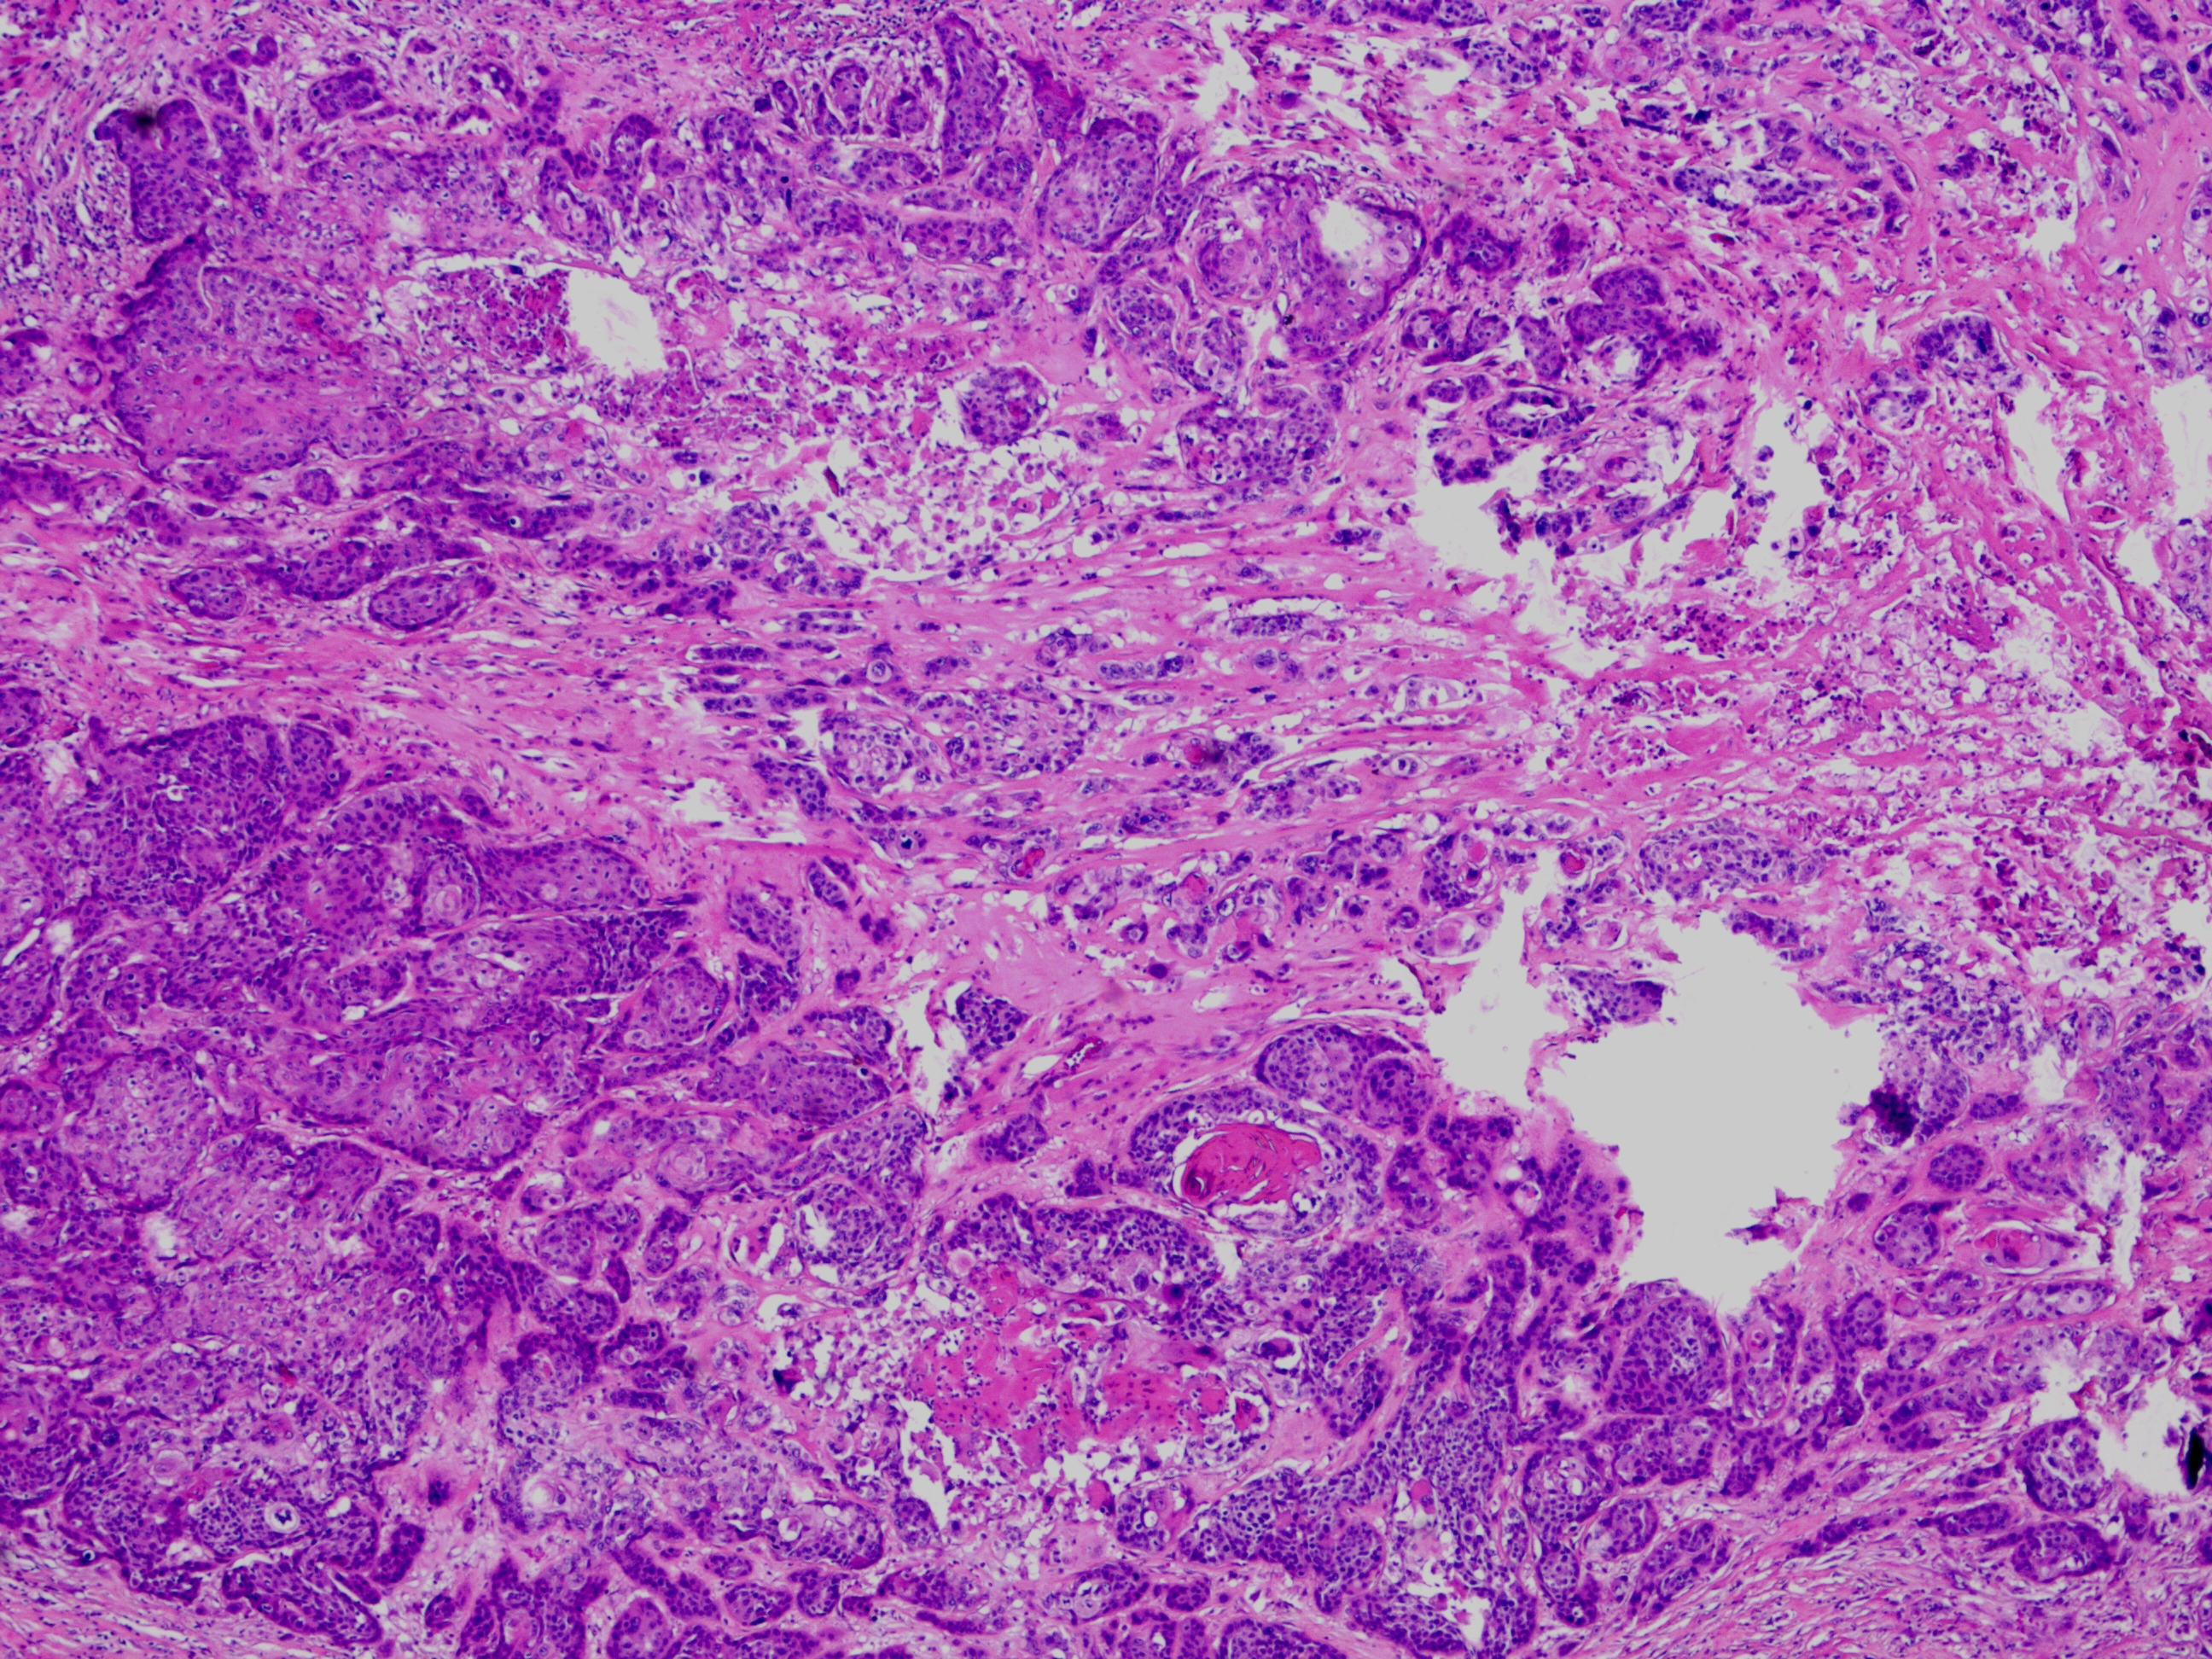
Figure 1. H&E, 4× objective.
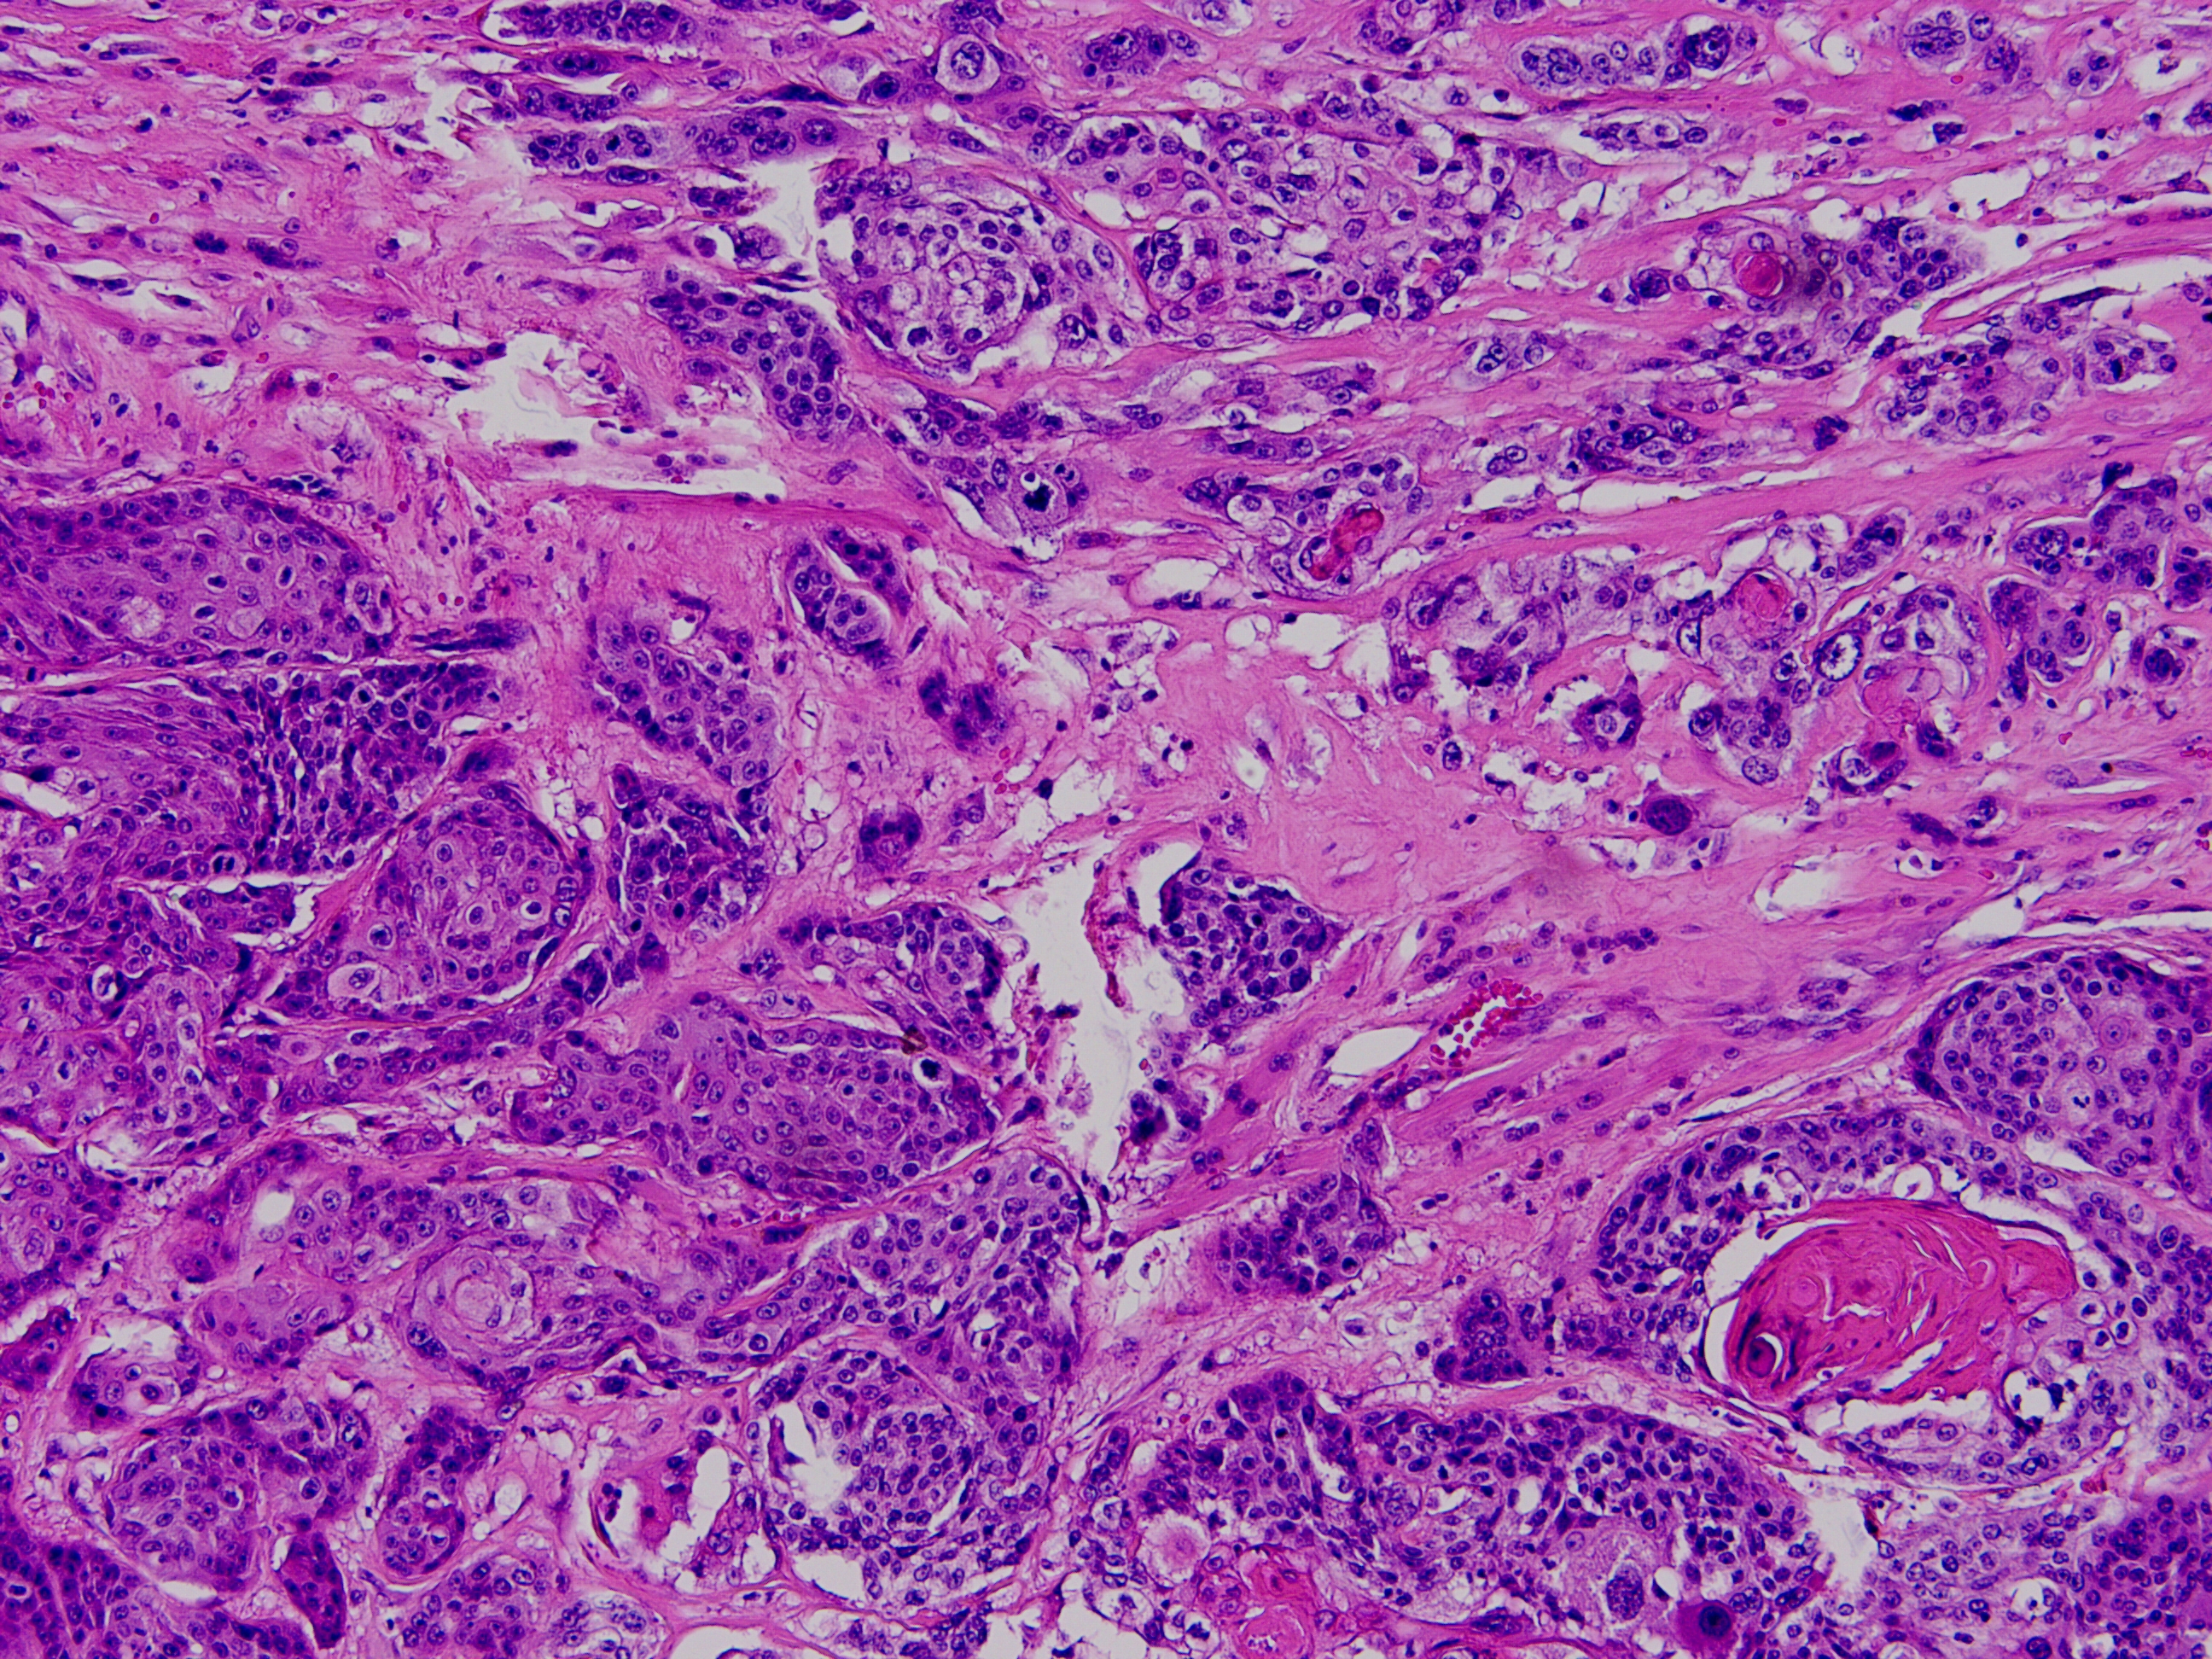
Figure 2. H&E, 10× objective.
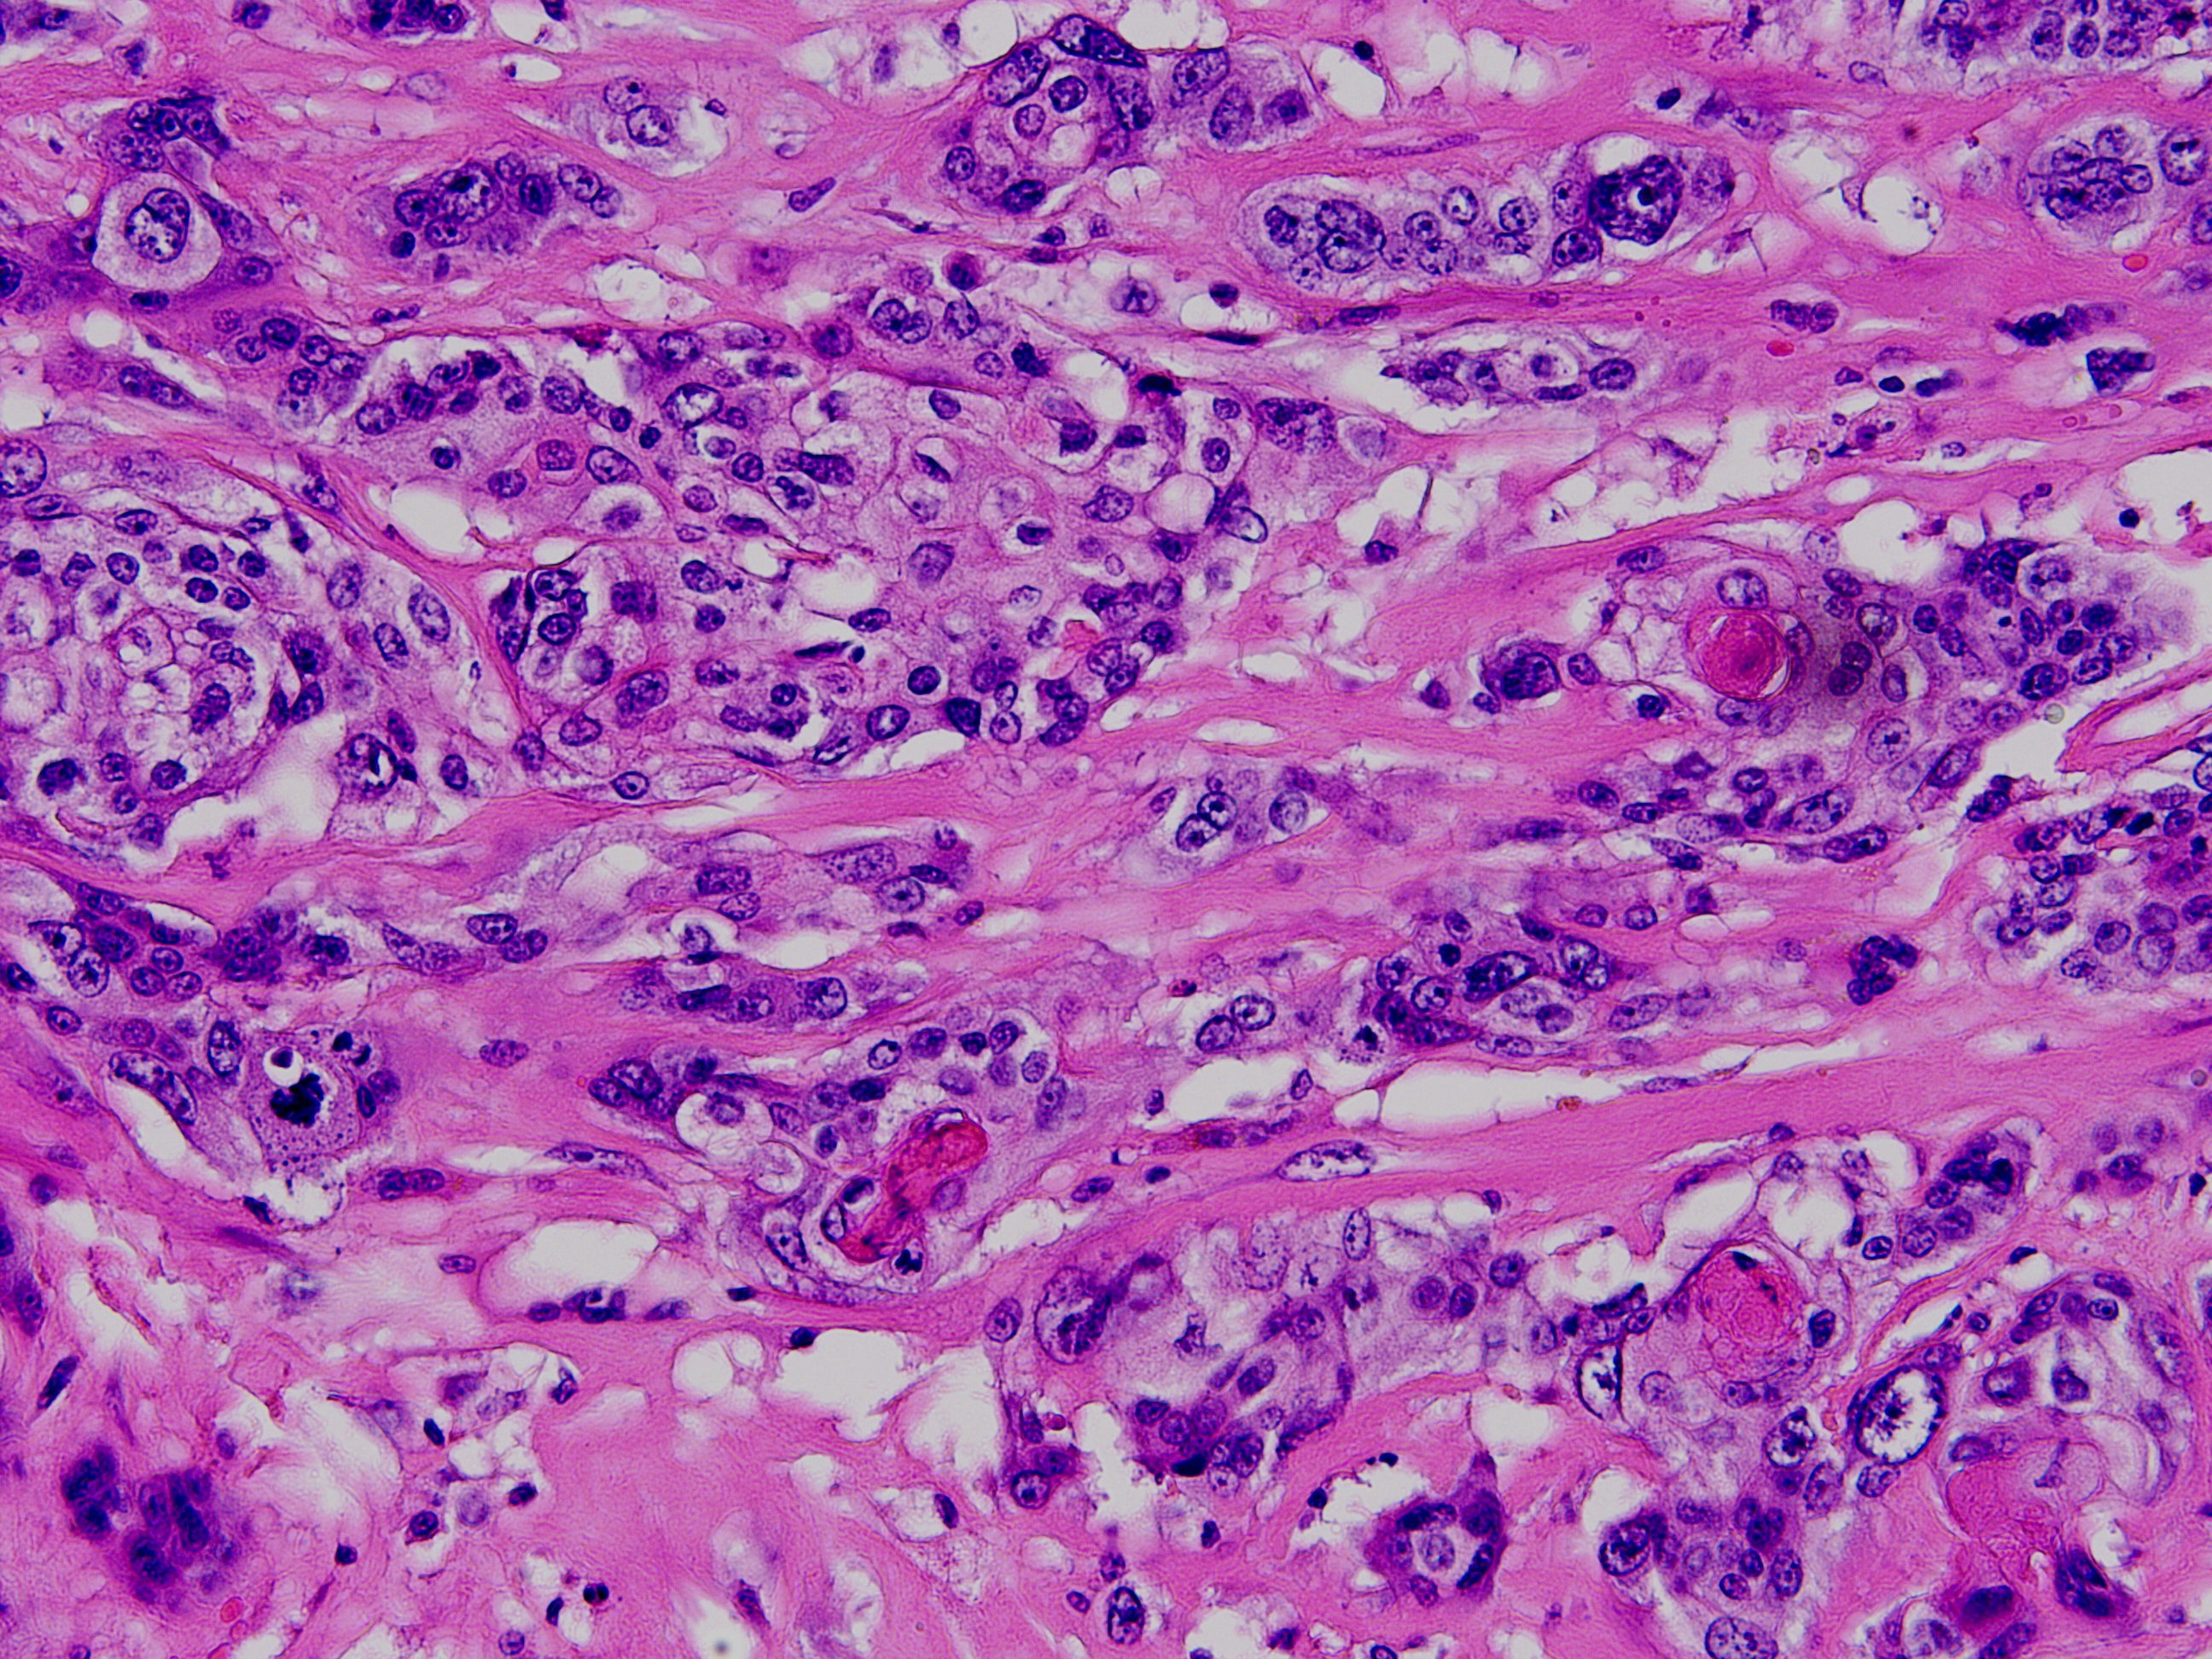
Figure 3. H&E, 20× objective.
Three microscope photos: a lesion removed from the gingiva or jaw, stained with H&E, showing the tumor core.
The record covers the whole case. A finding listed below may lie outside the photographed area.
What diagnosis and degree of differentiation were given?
Moderately differentiated oral squamous cell carcinoma.
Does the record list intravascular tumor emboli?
No, none was recorded.
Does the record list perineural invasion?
Yes, this was recorded.
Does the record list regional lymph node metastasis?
No, none was recorded.
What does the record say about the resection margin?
Negative.